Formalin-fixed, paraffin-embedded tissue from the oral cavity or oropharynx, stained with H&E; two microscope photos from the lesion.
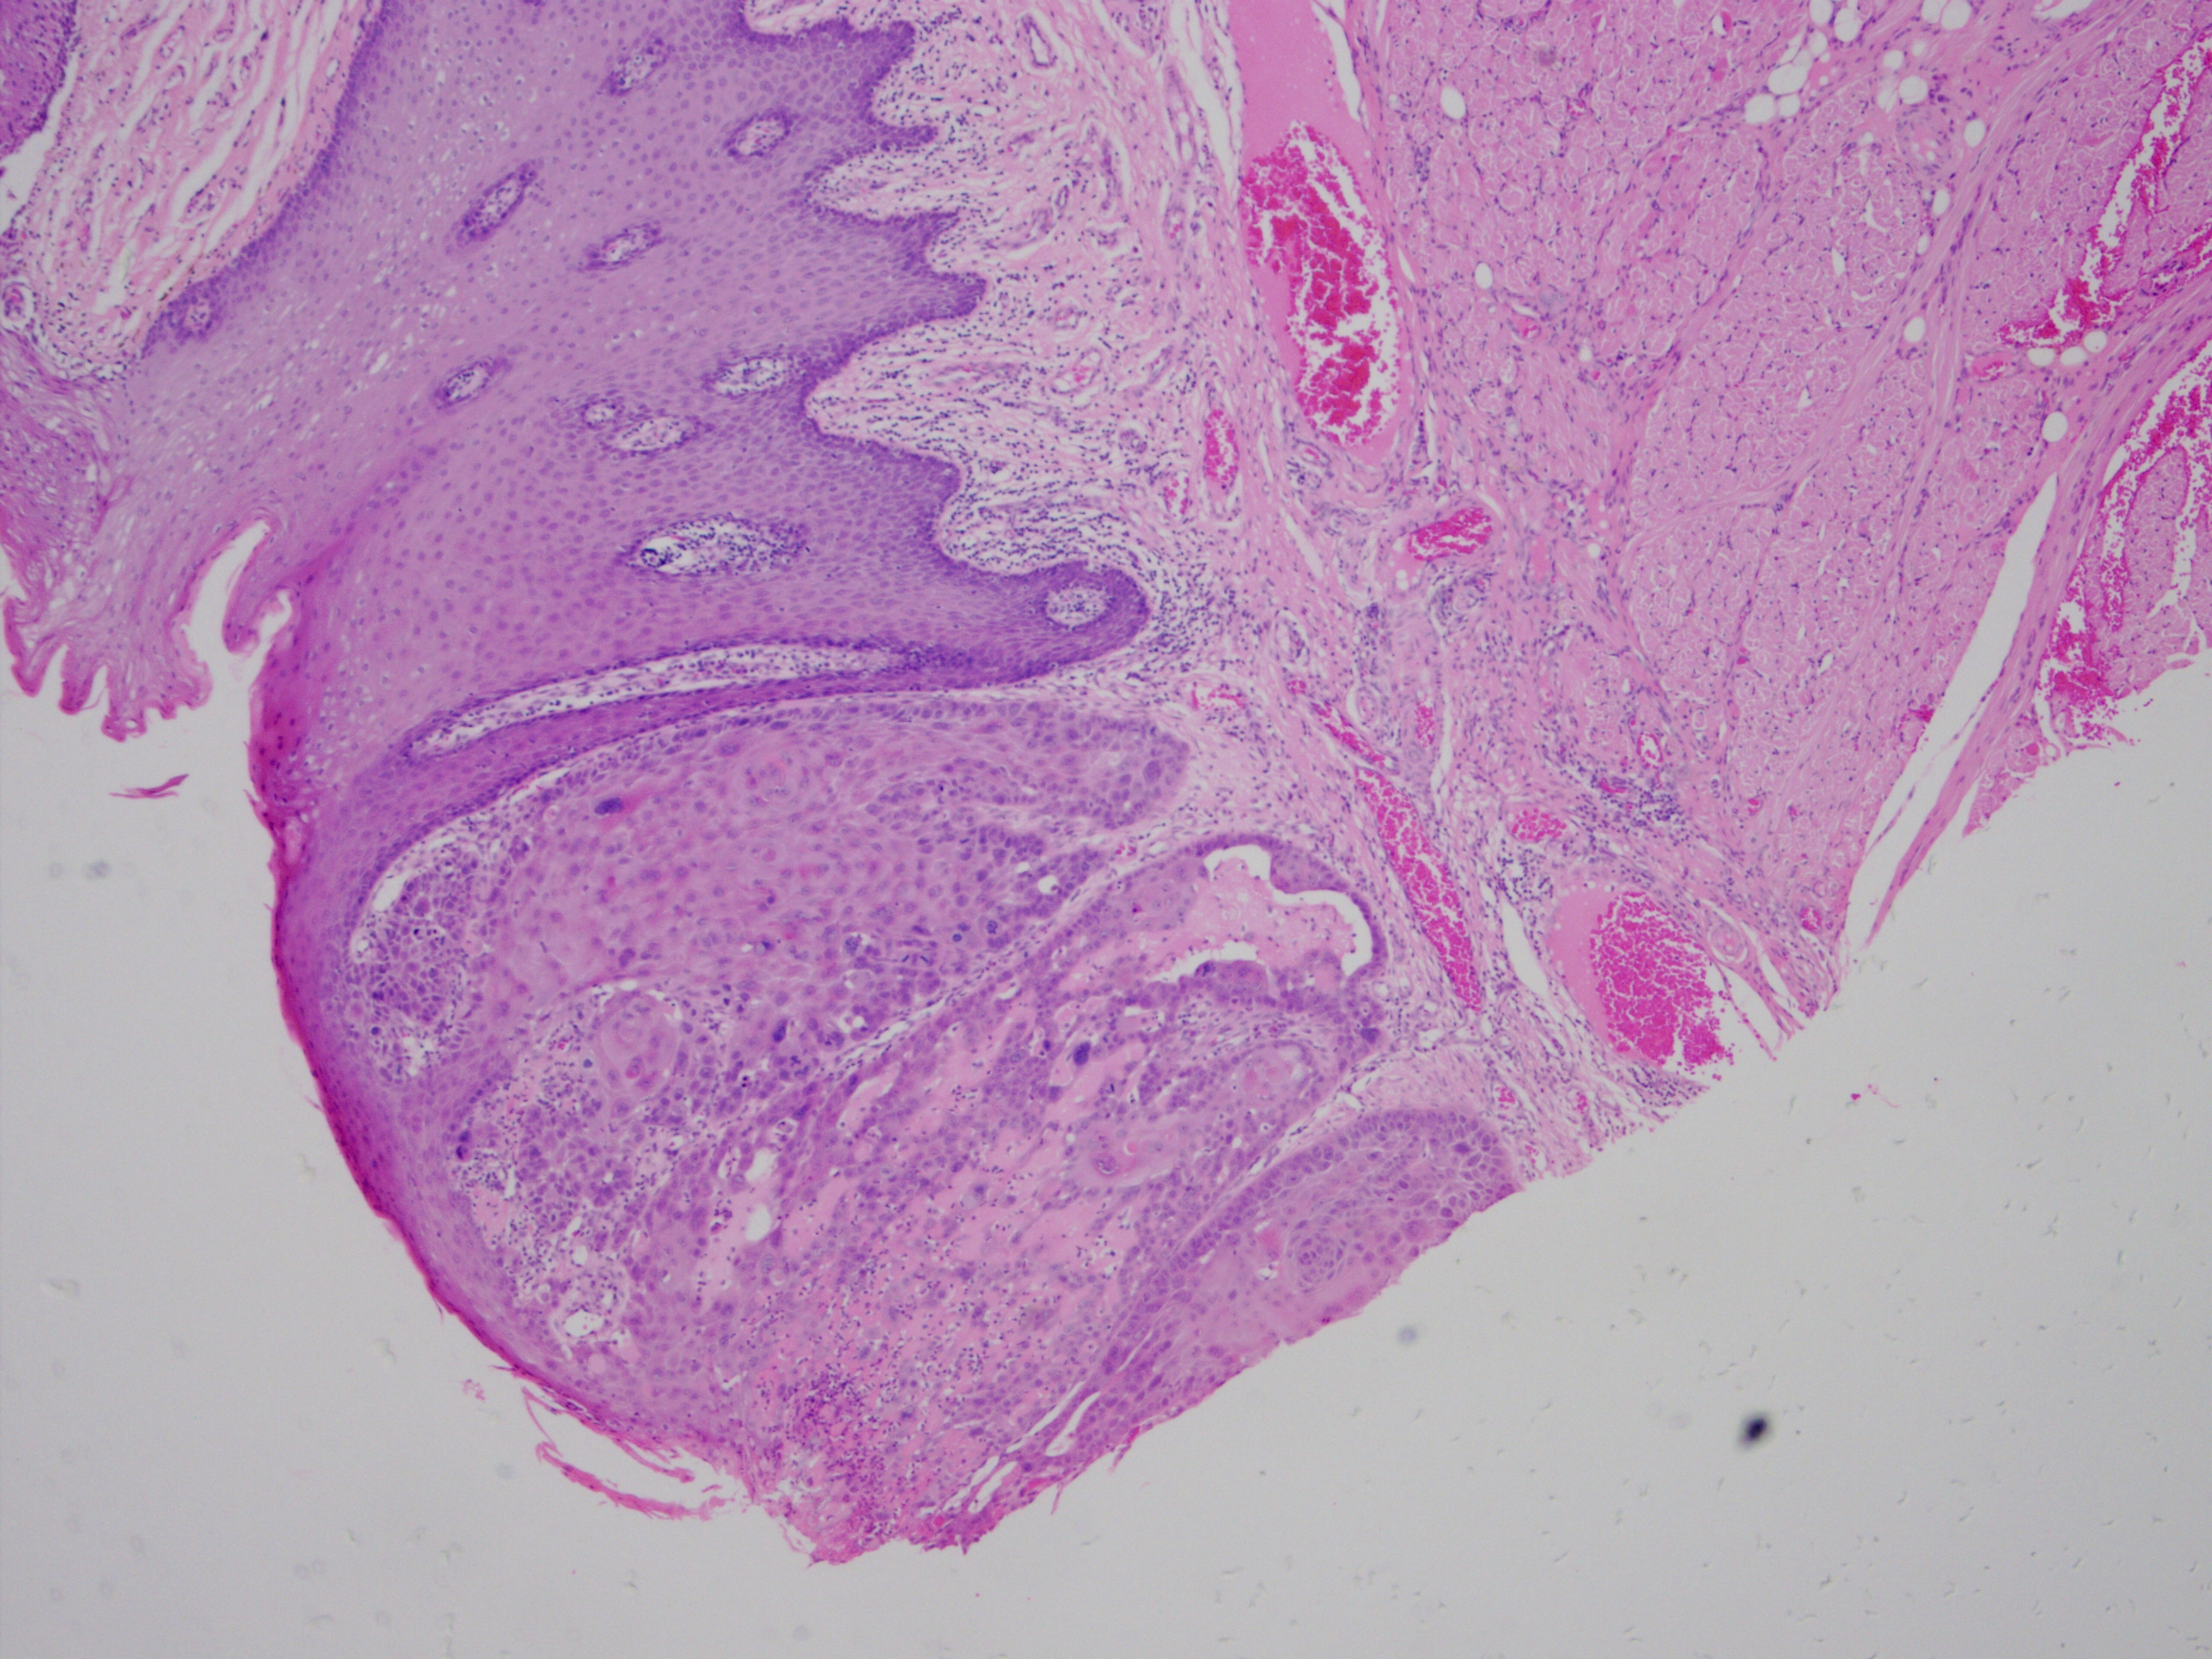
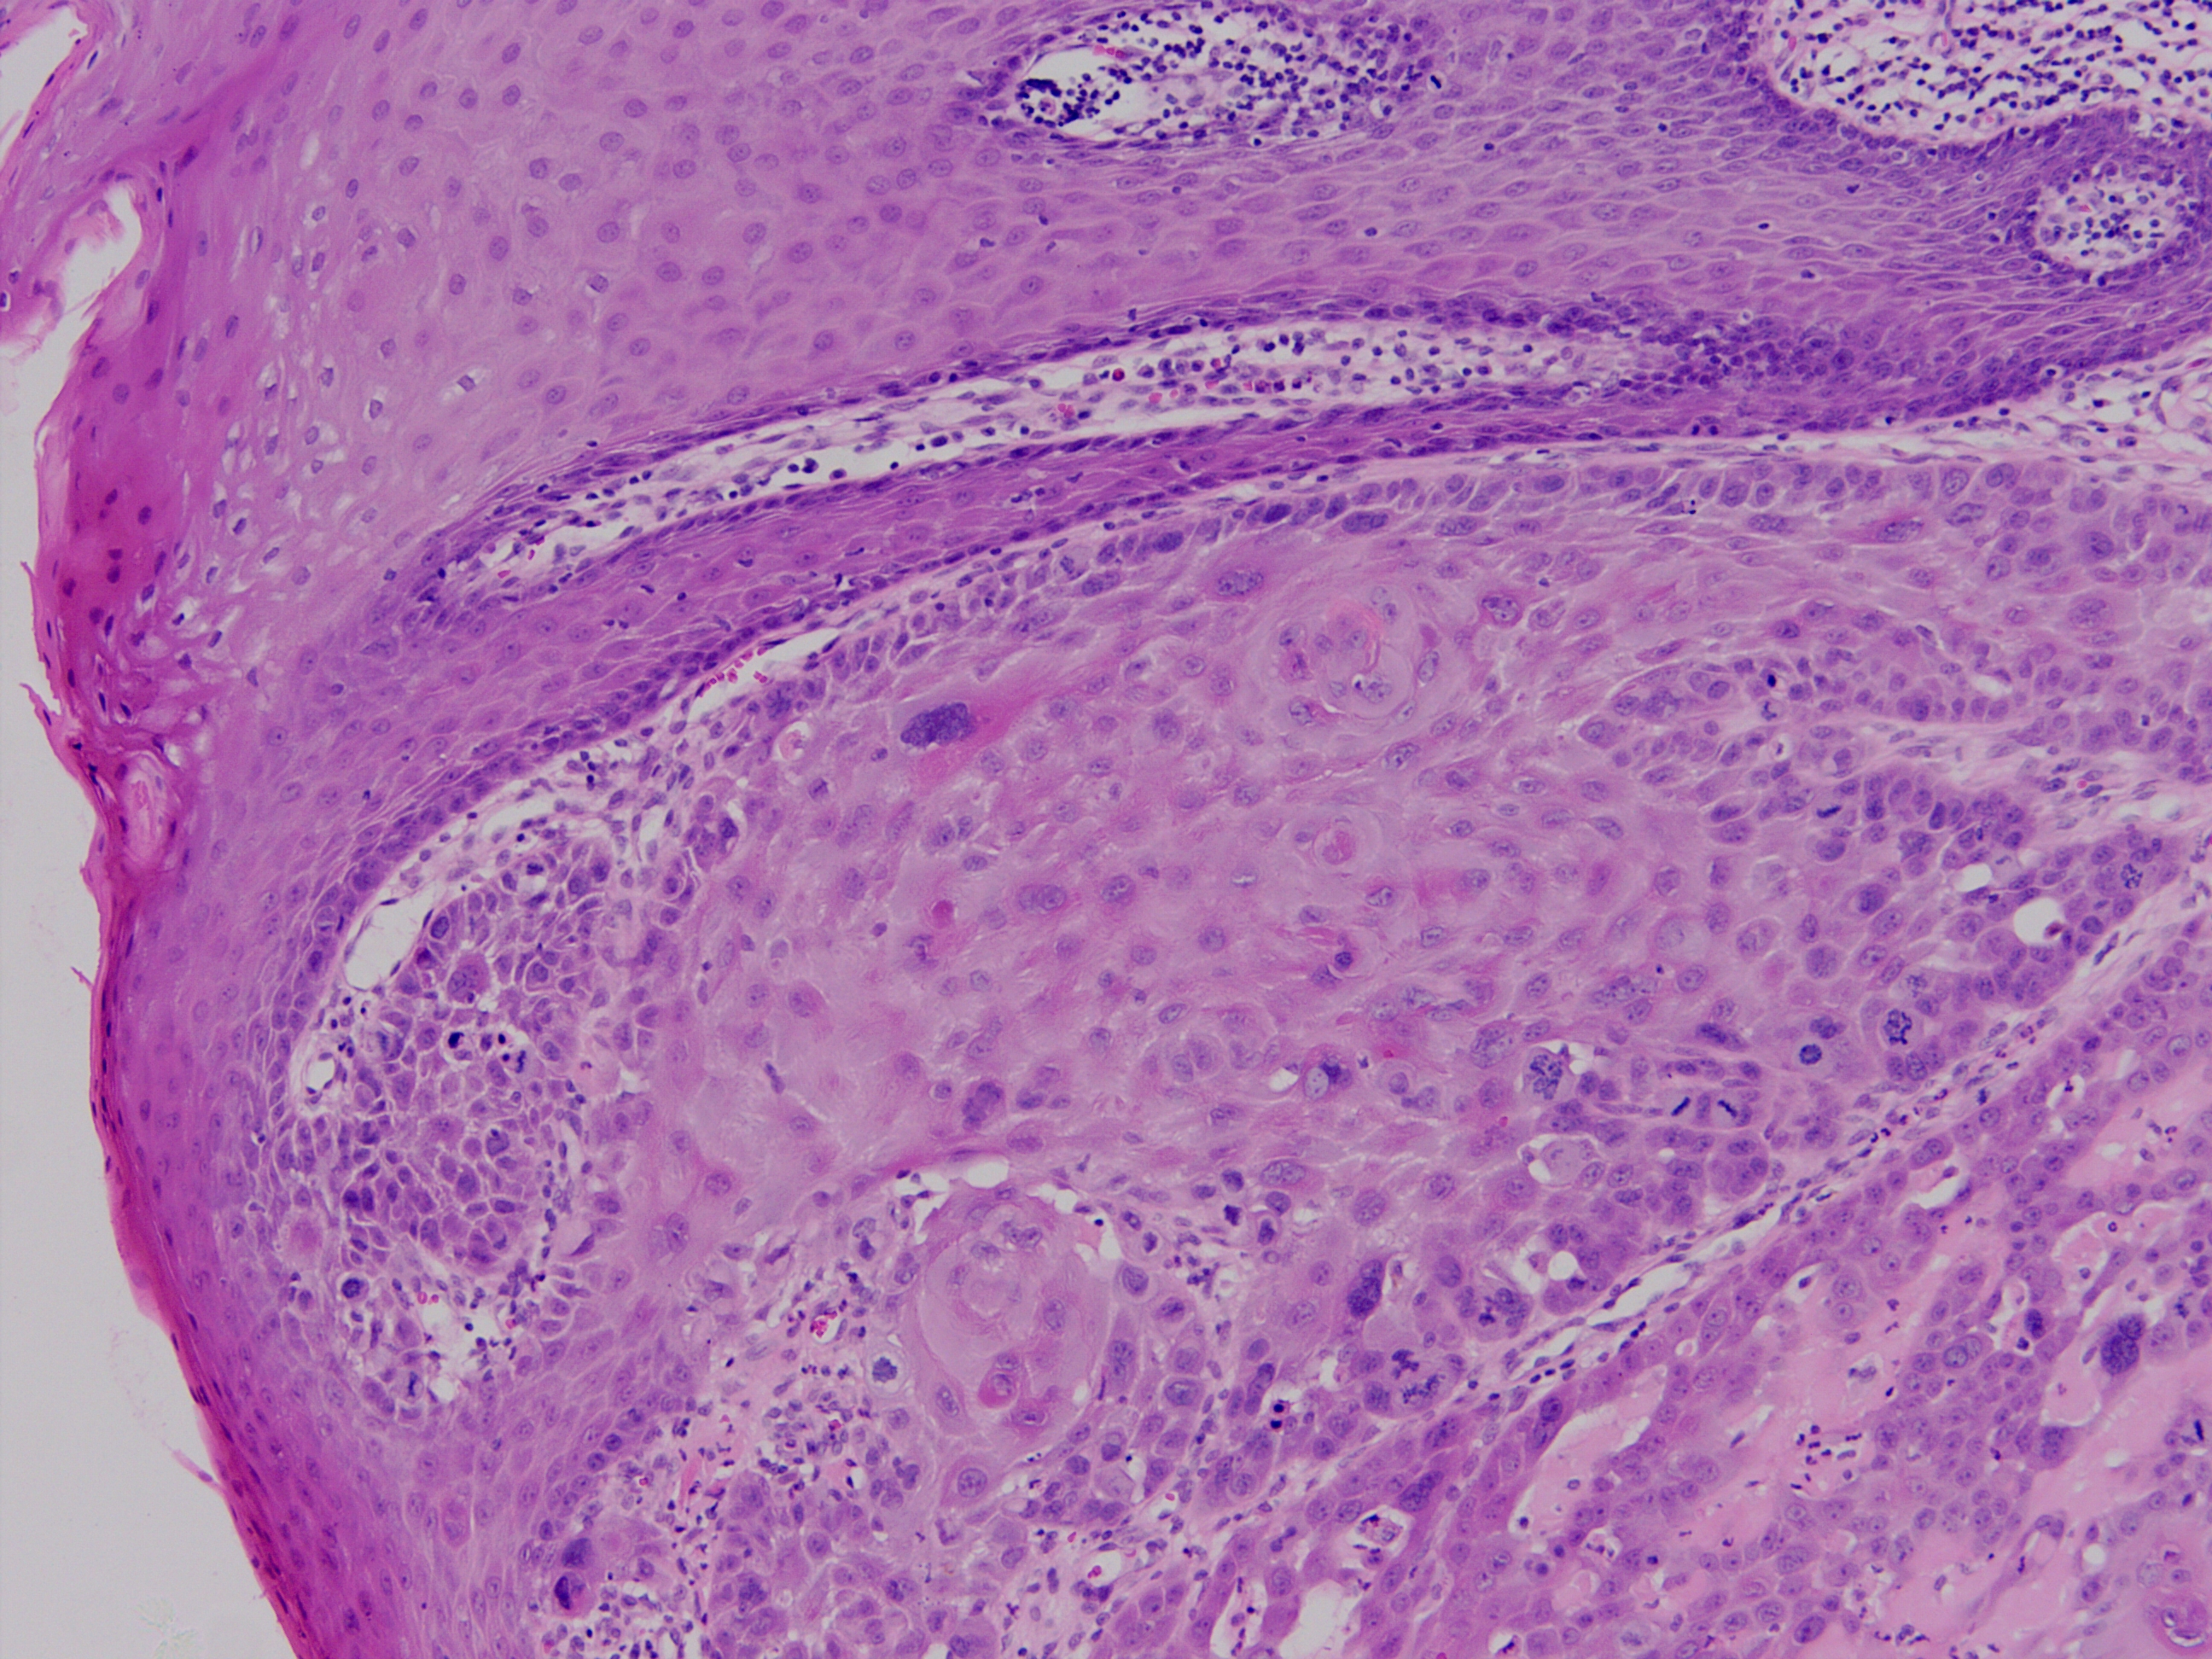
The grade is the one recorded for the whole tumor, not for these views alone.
Diagnosis: squamous cell carcinoma
Tumor differentiation: well differentiated